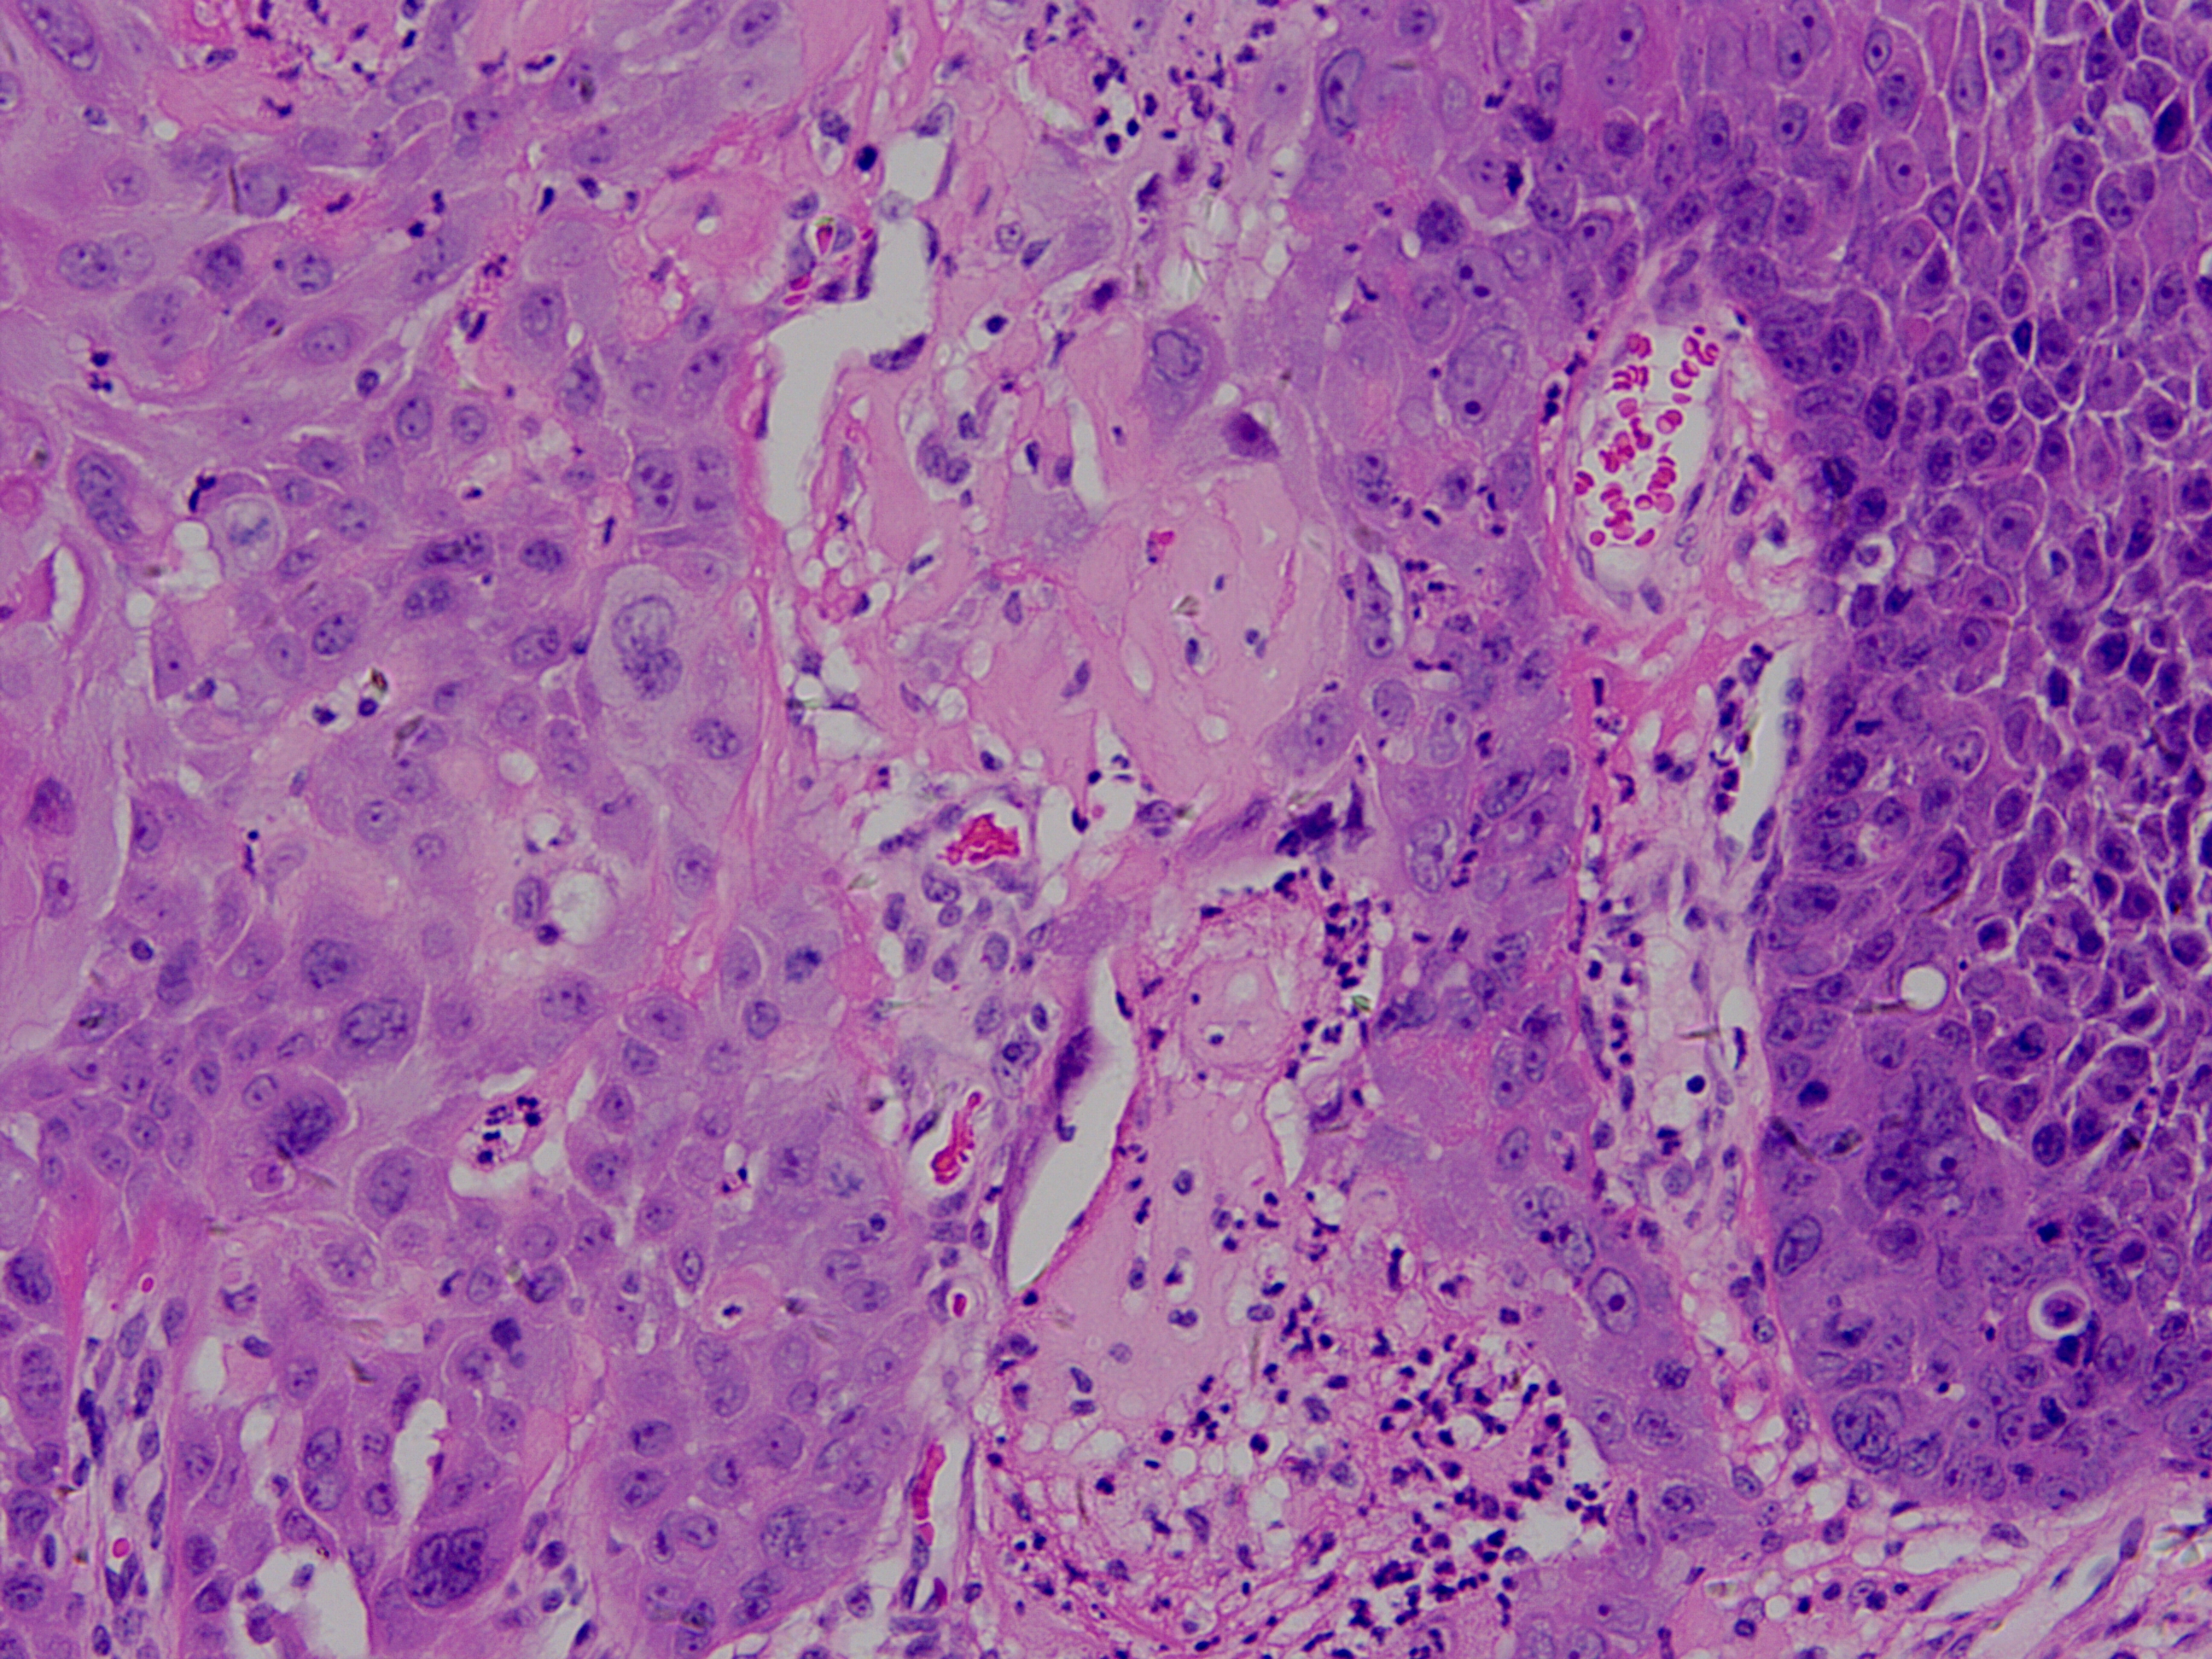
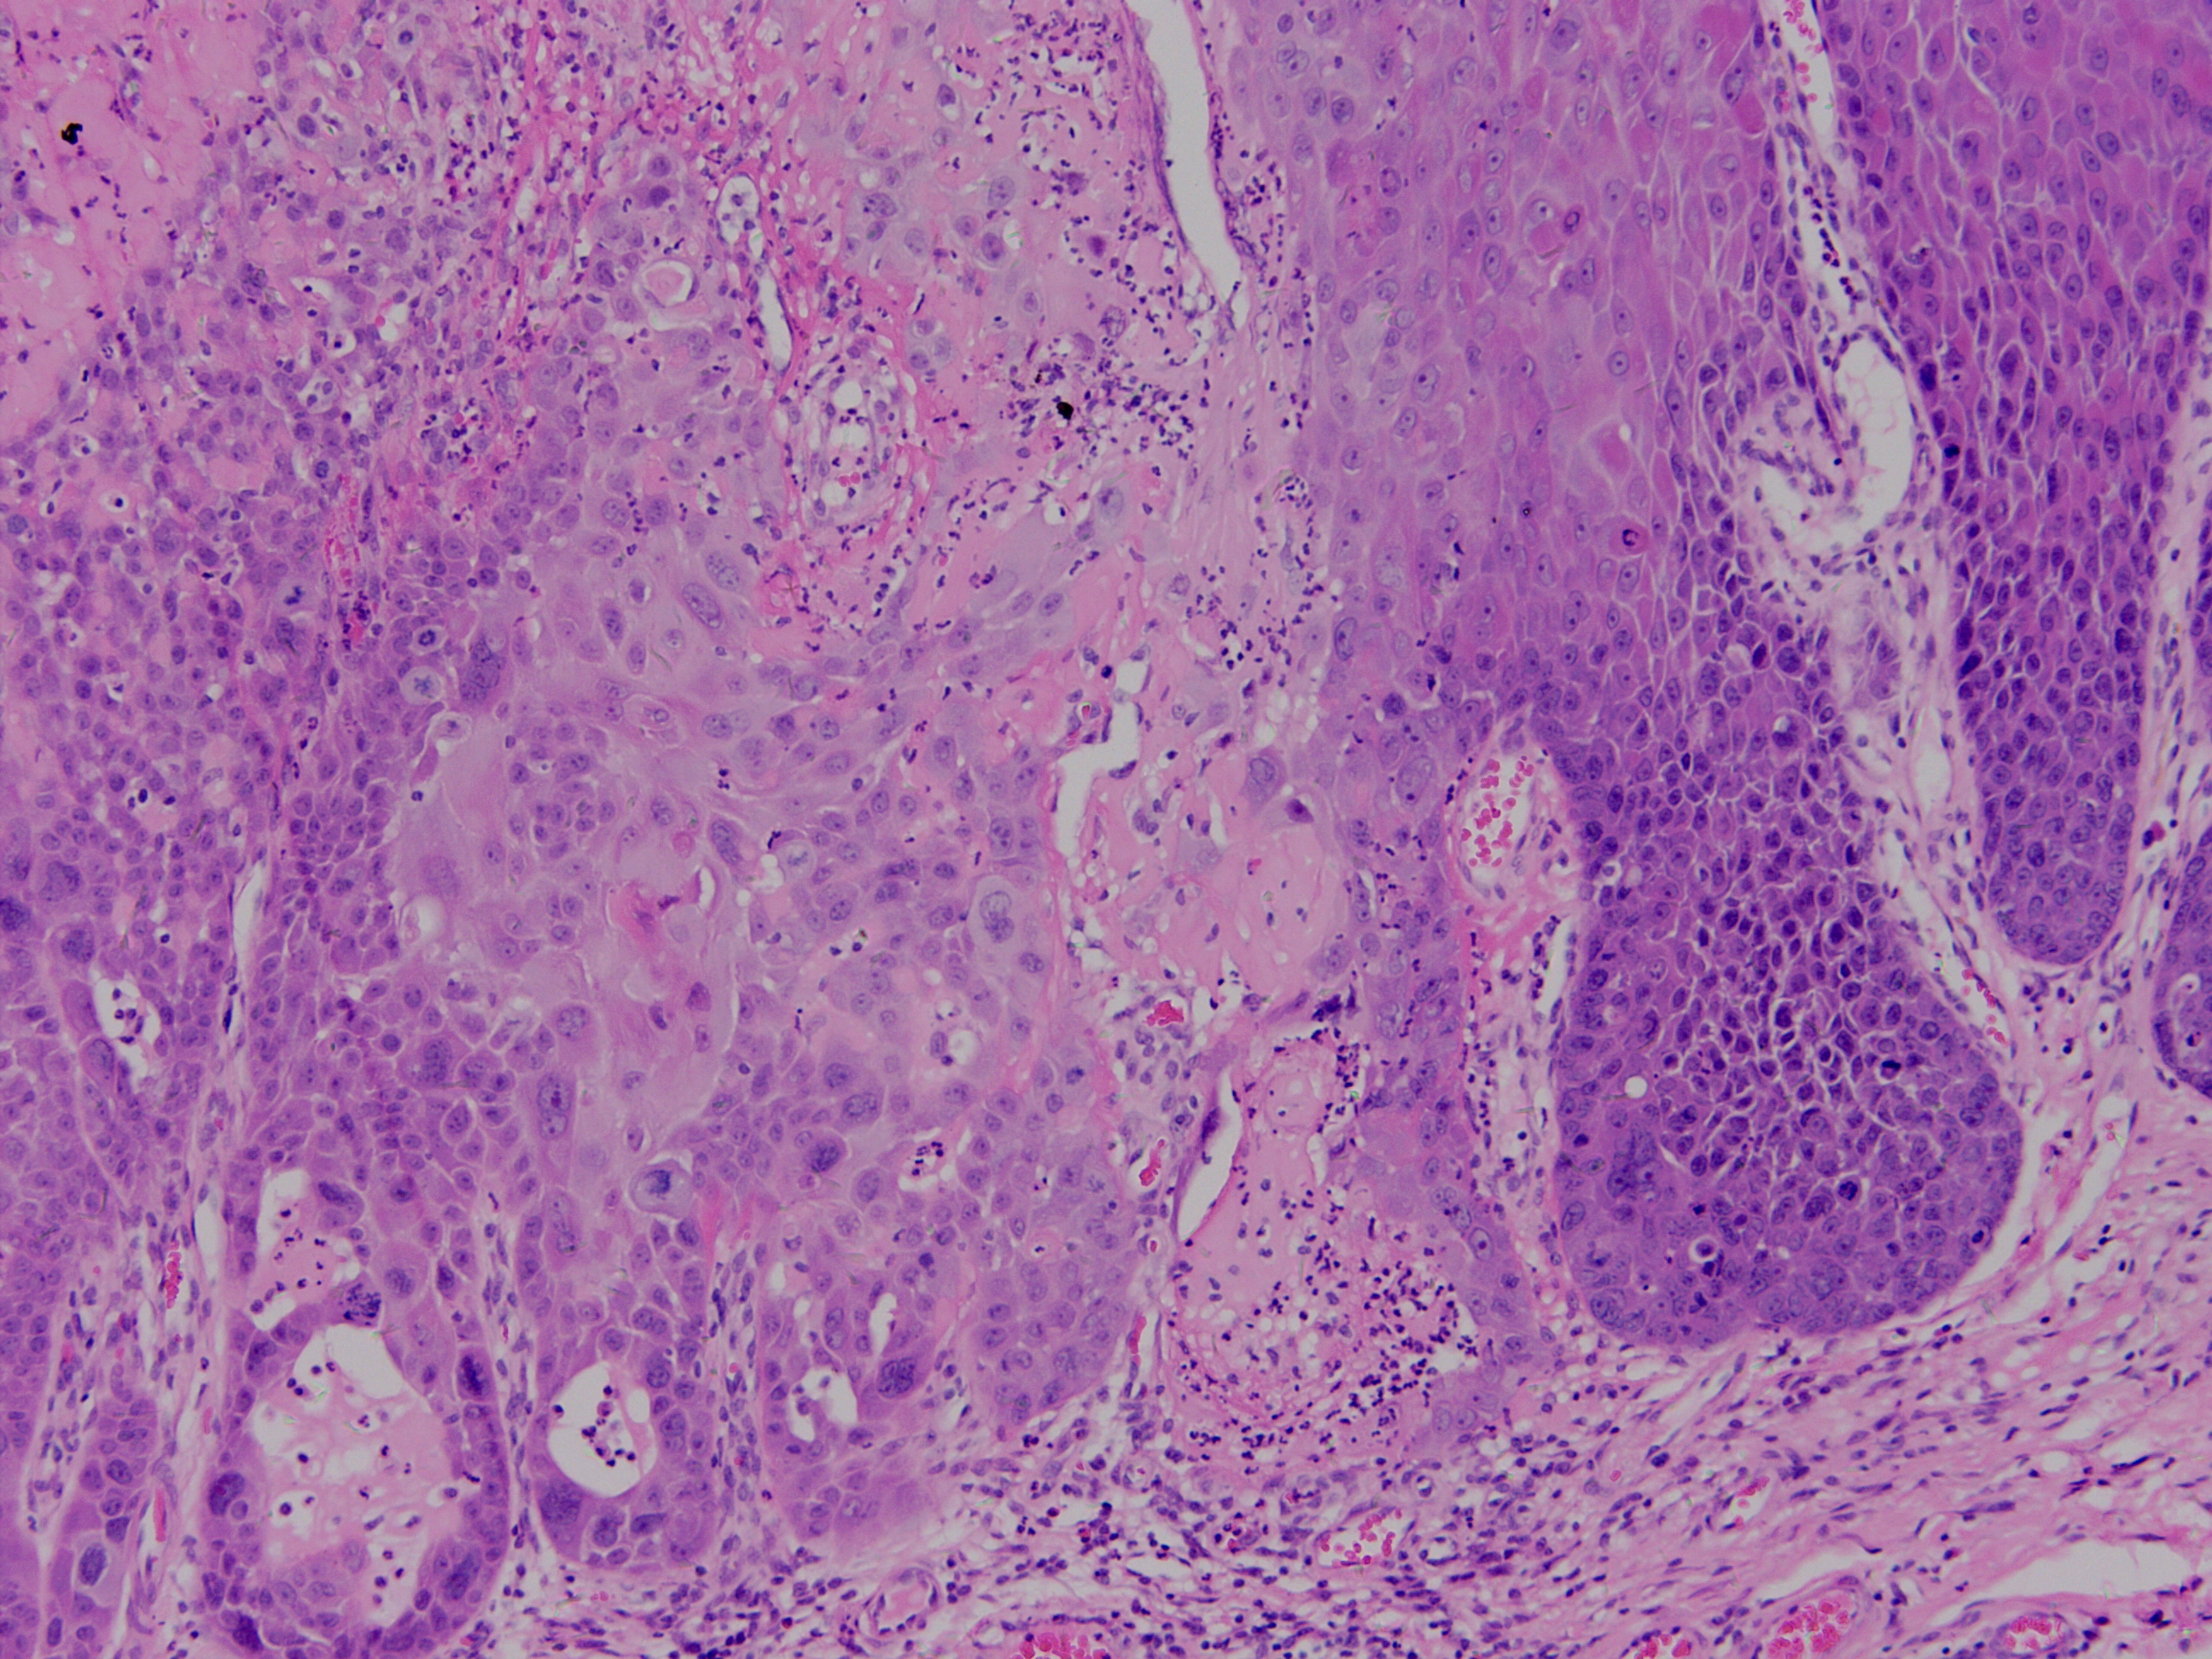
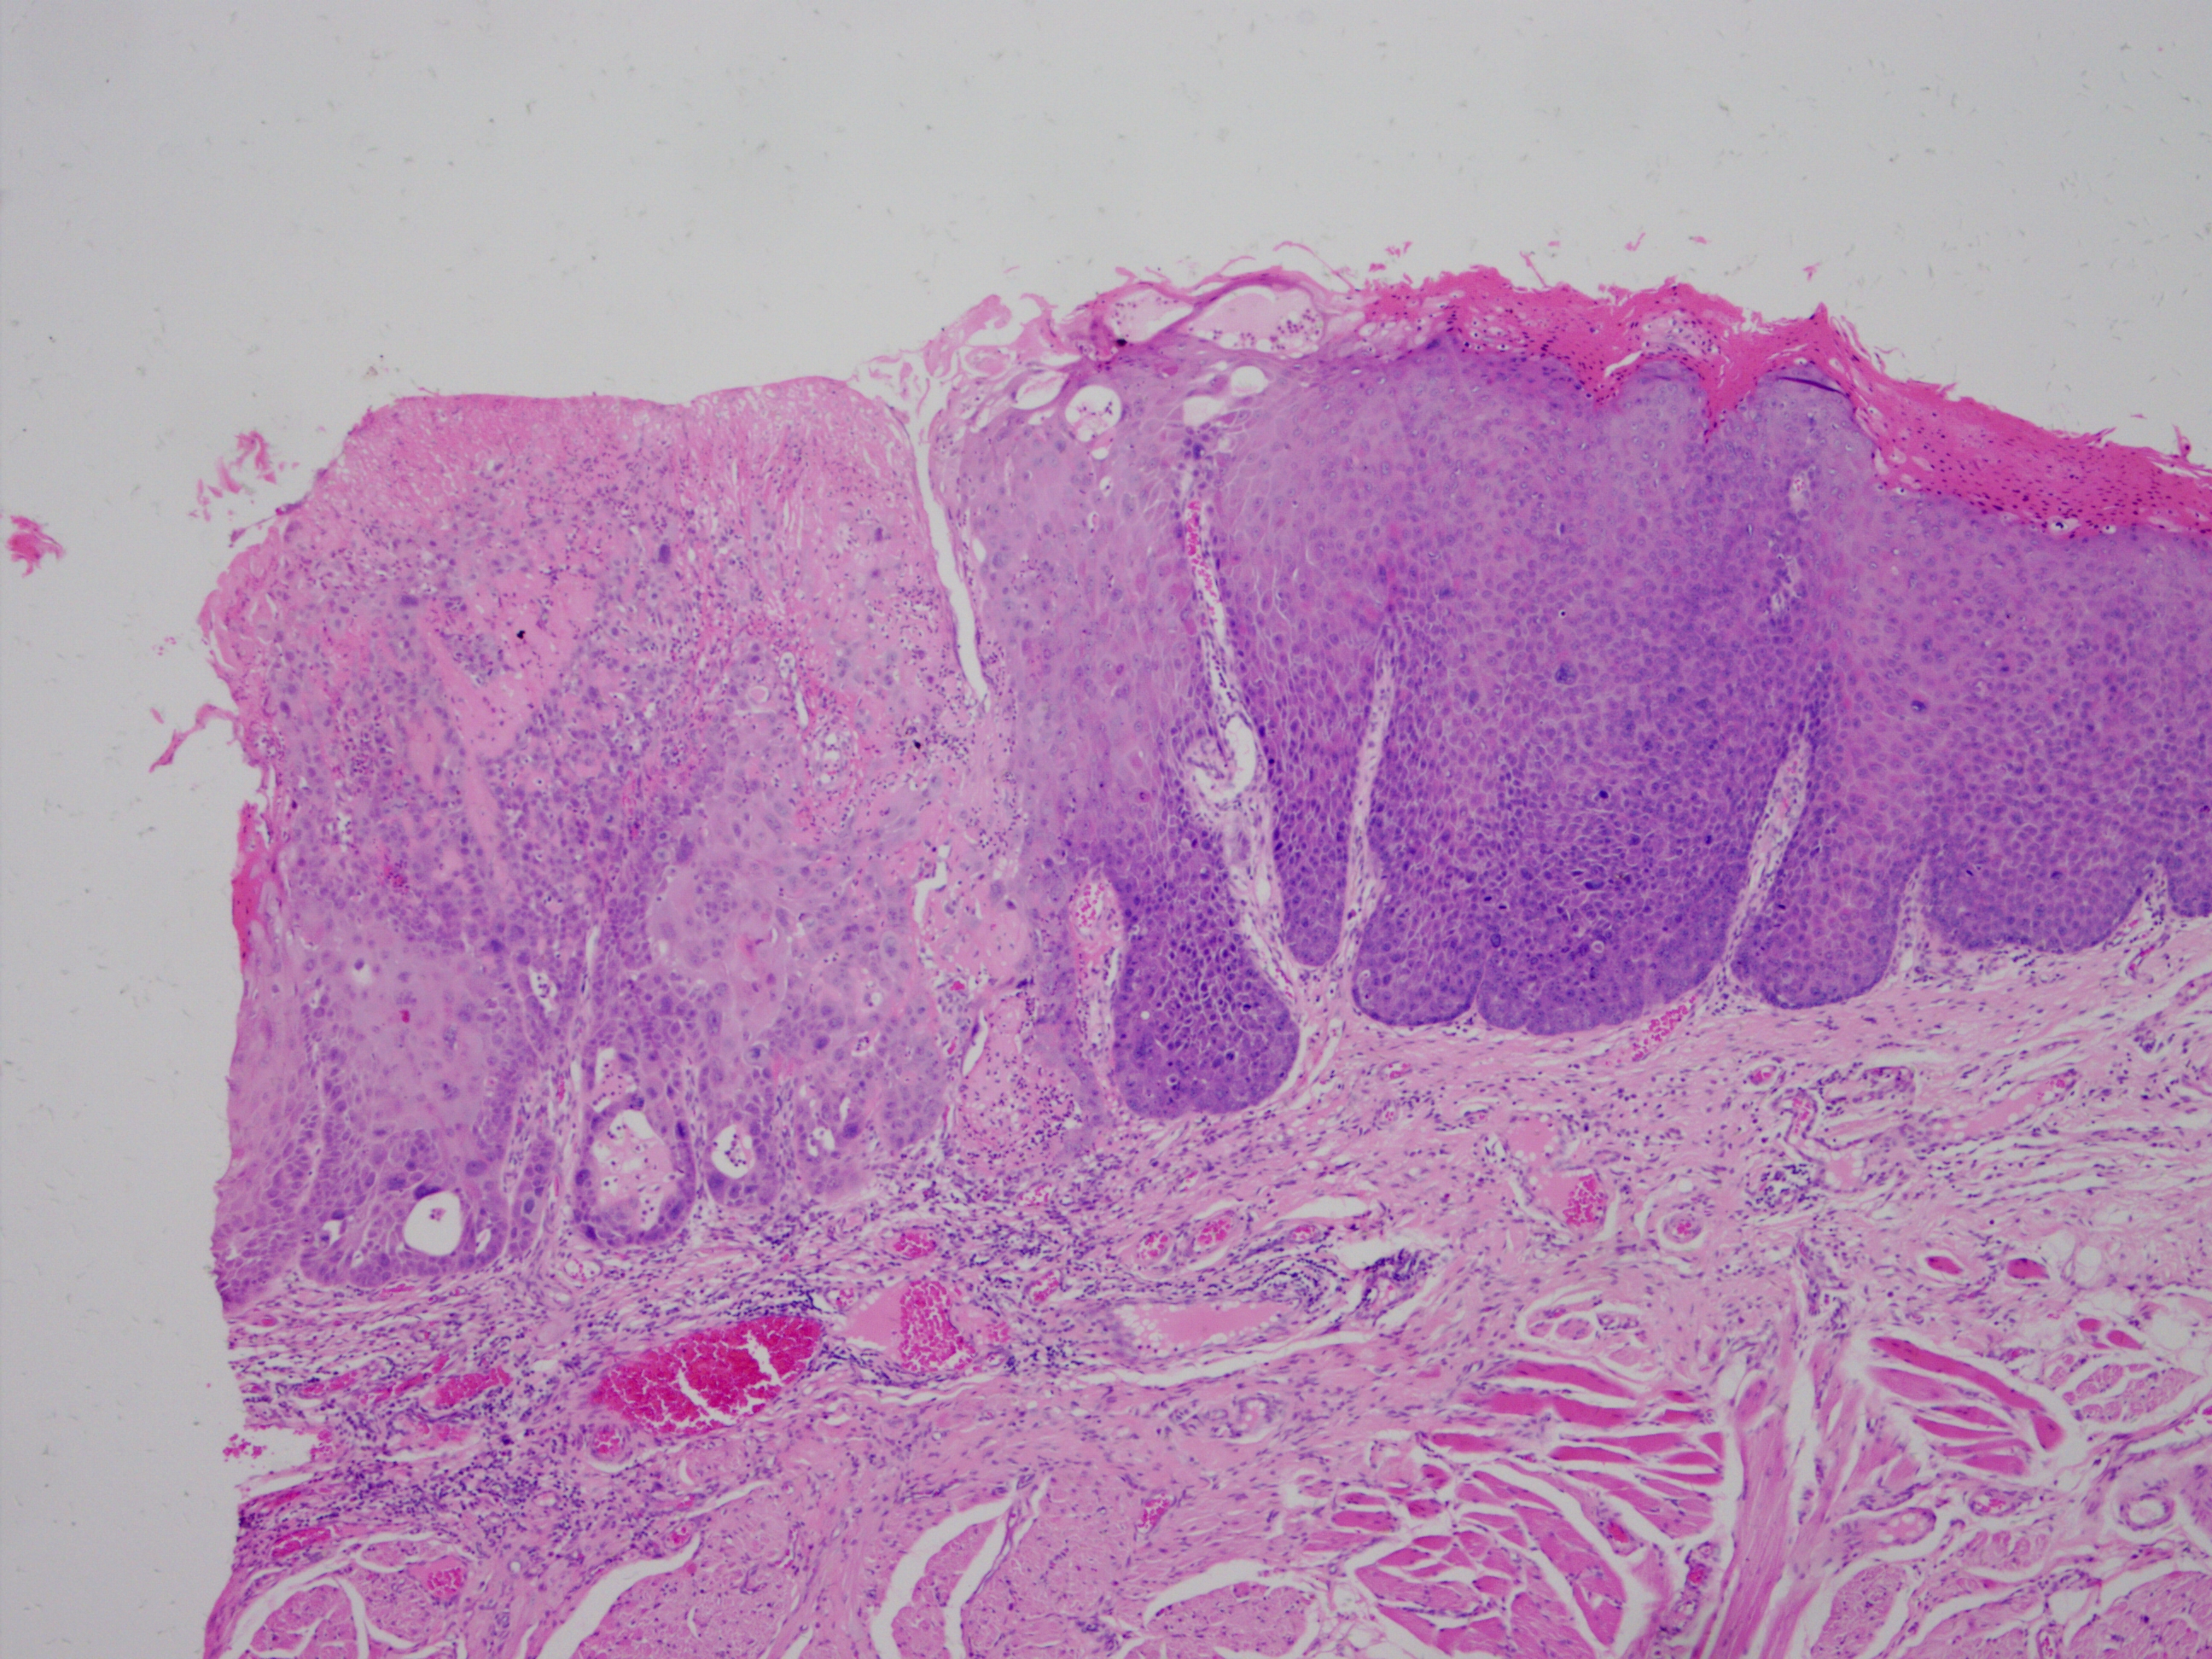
H&E section from the oral cavity or oropharynx showing the center of the lesion with objectives of 20×, 10× and 4×, in that order.
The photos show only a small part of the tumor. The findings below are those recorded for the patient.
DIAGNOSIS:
Well differentiated squamous cell carcinoma of the oral cavity or oropharynx.
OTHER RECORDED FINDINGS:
There is no record of vascular invasion or perineural invasion. The surgical margin was recorded as clear of tumor.